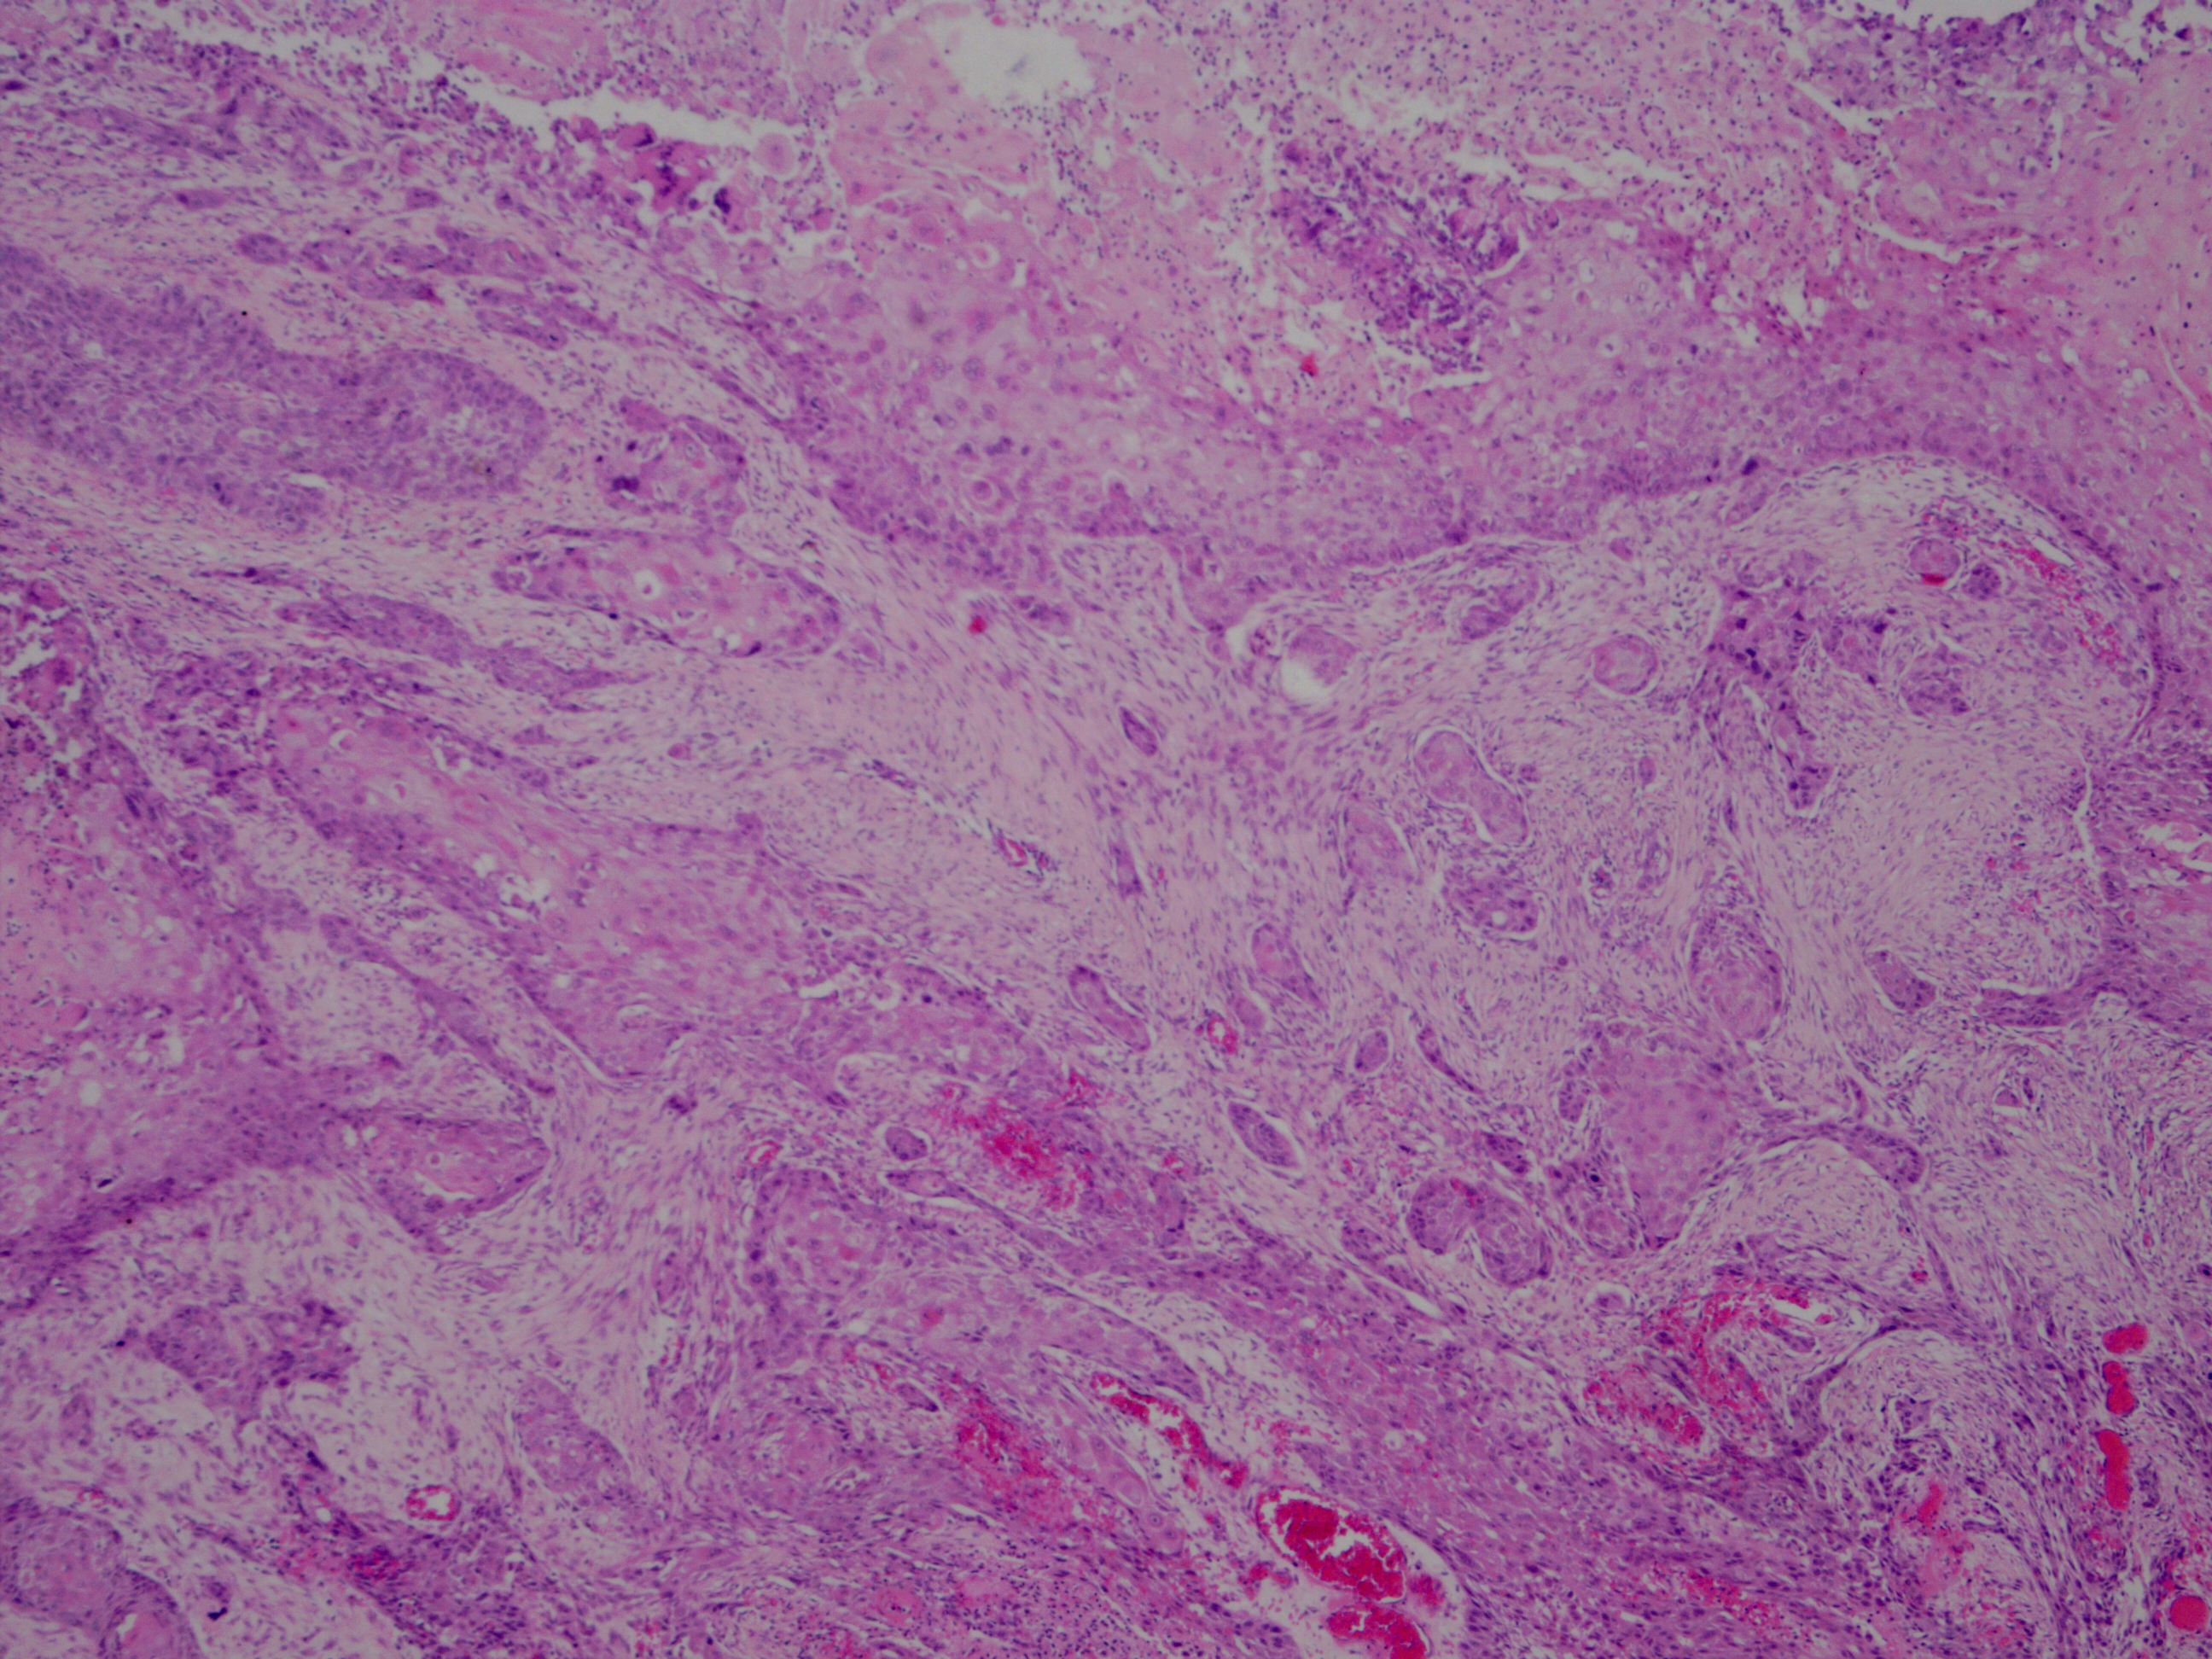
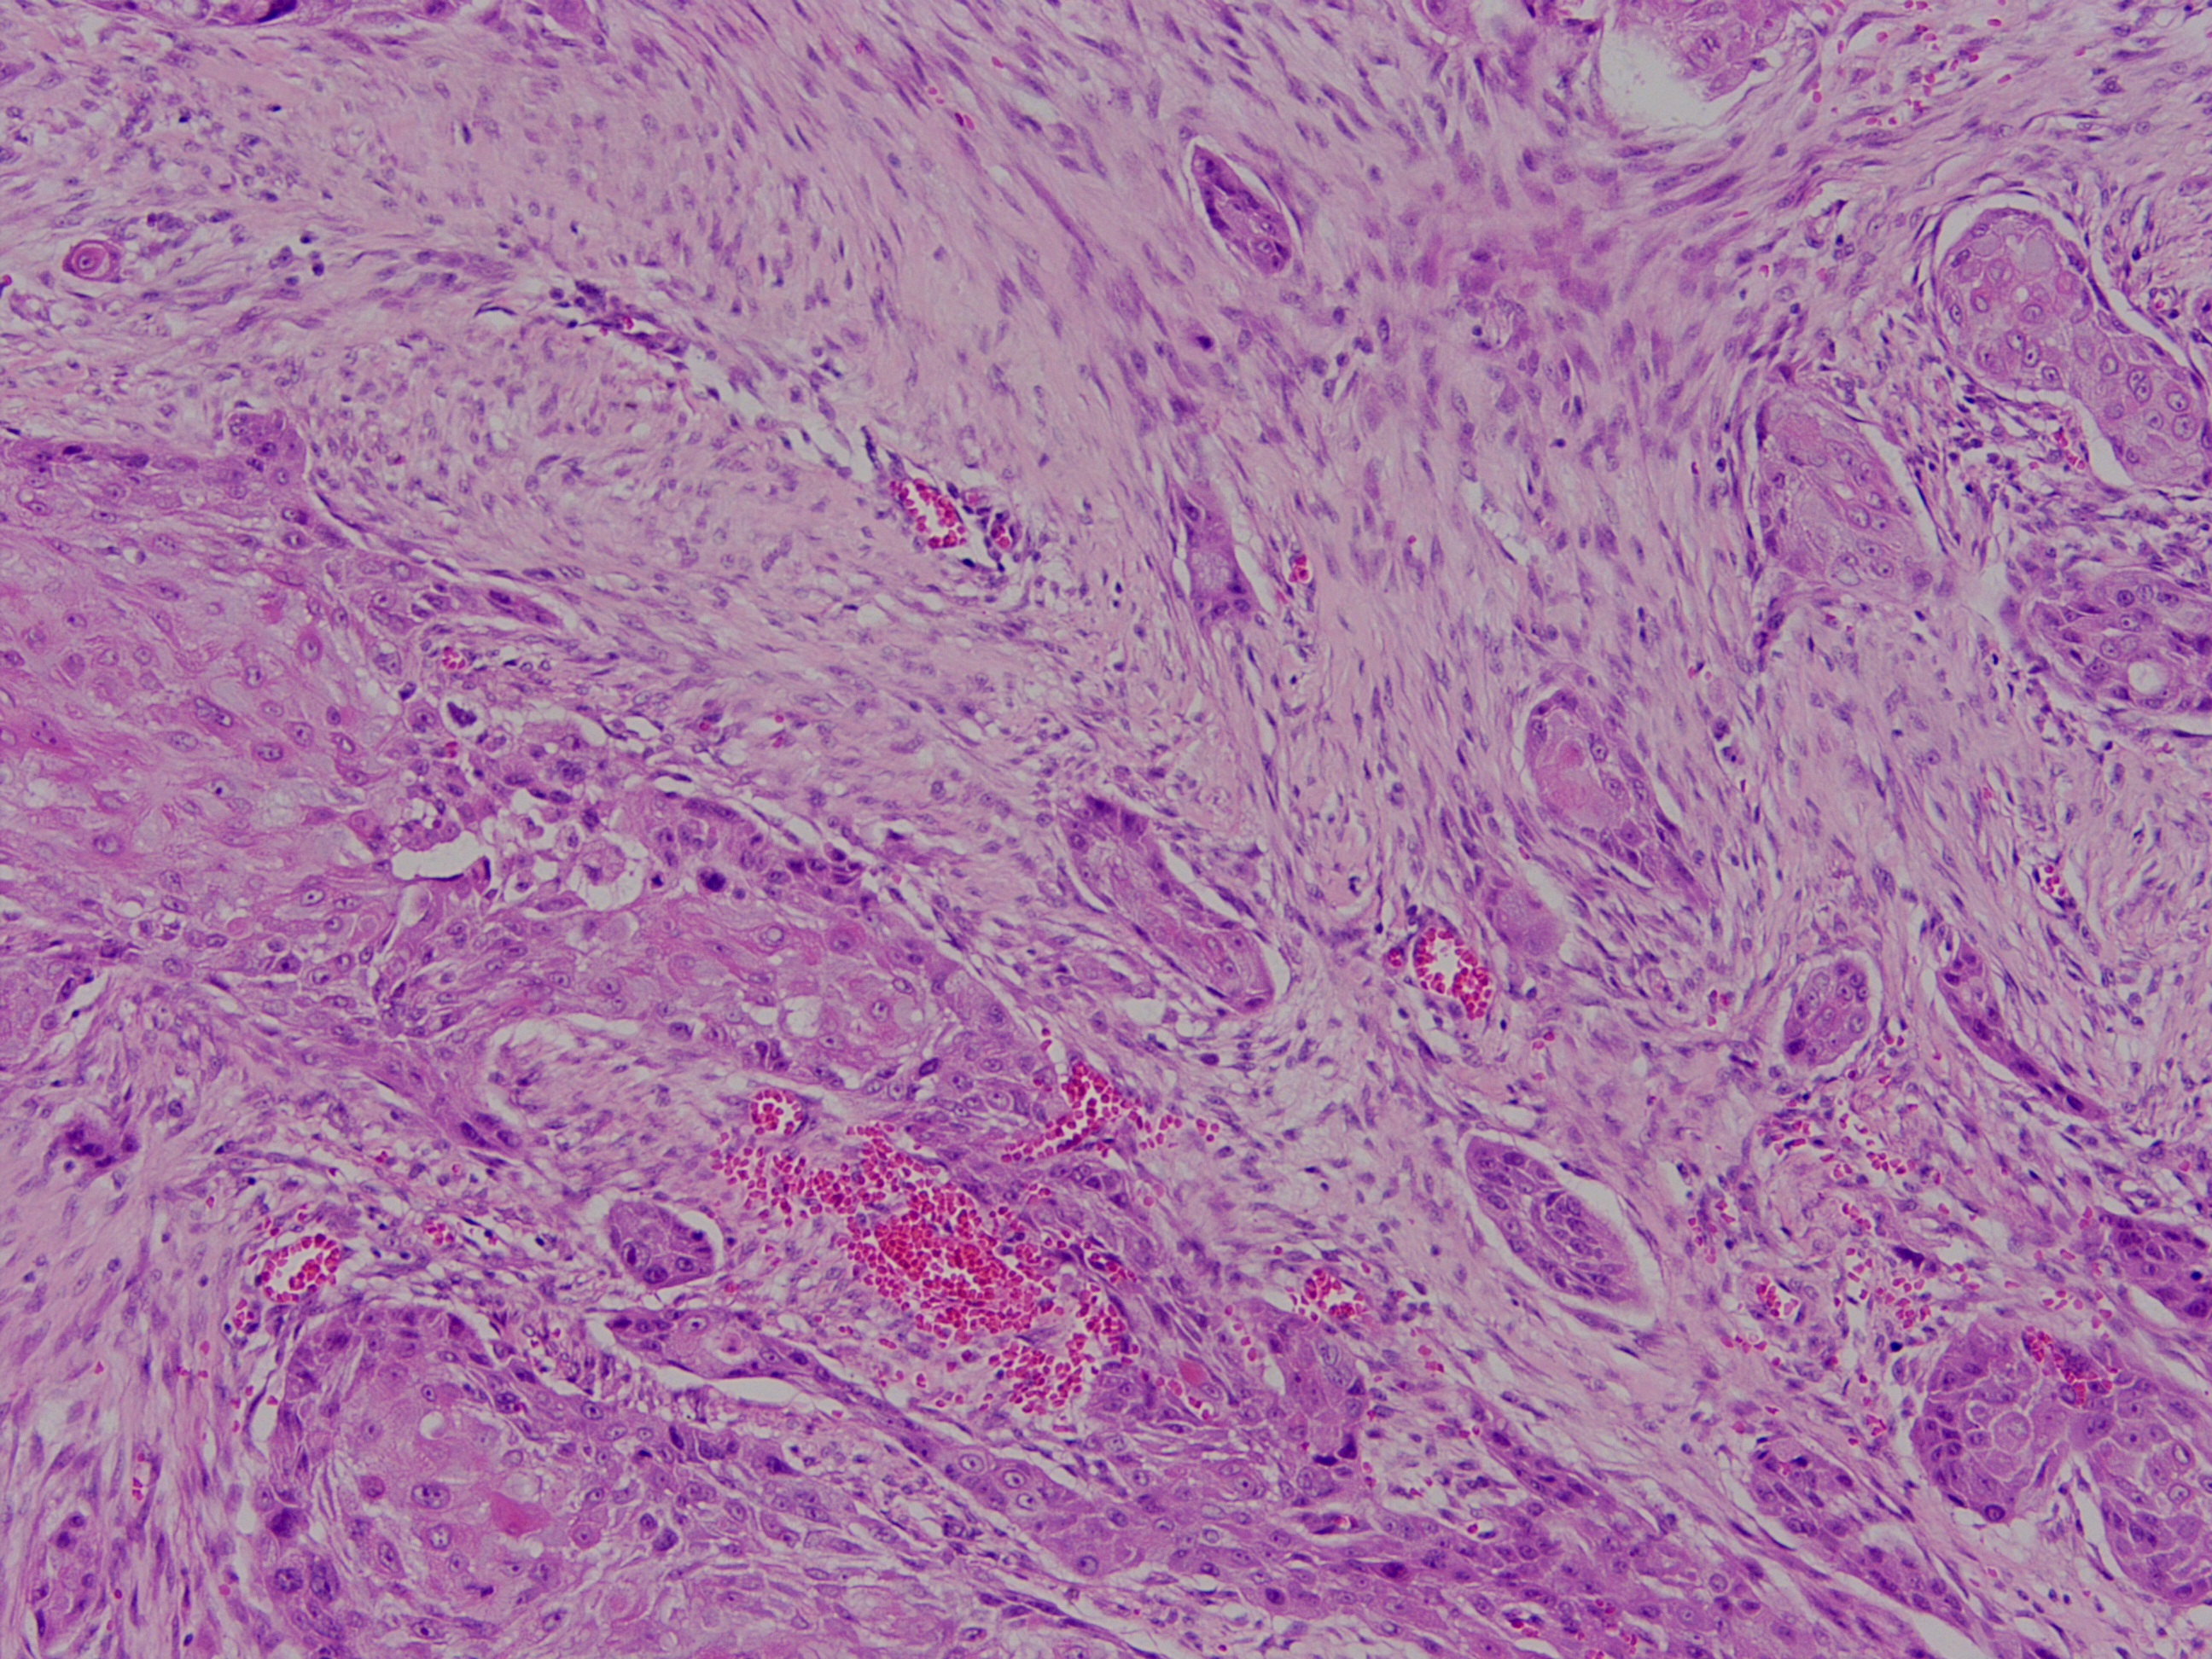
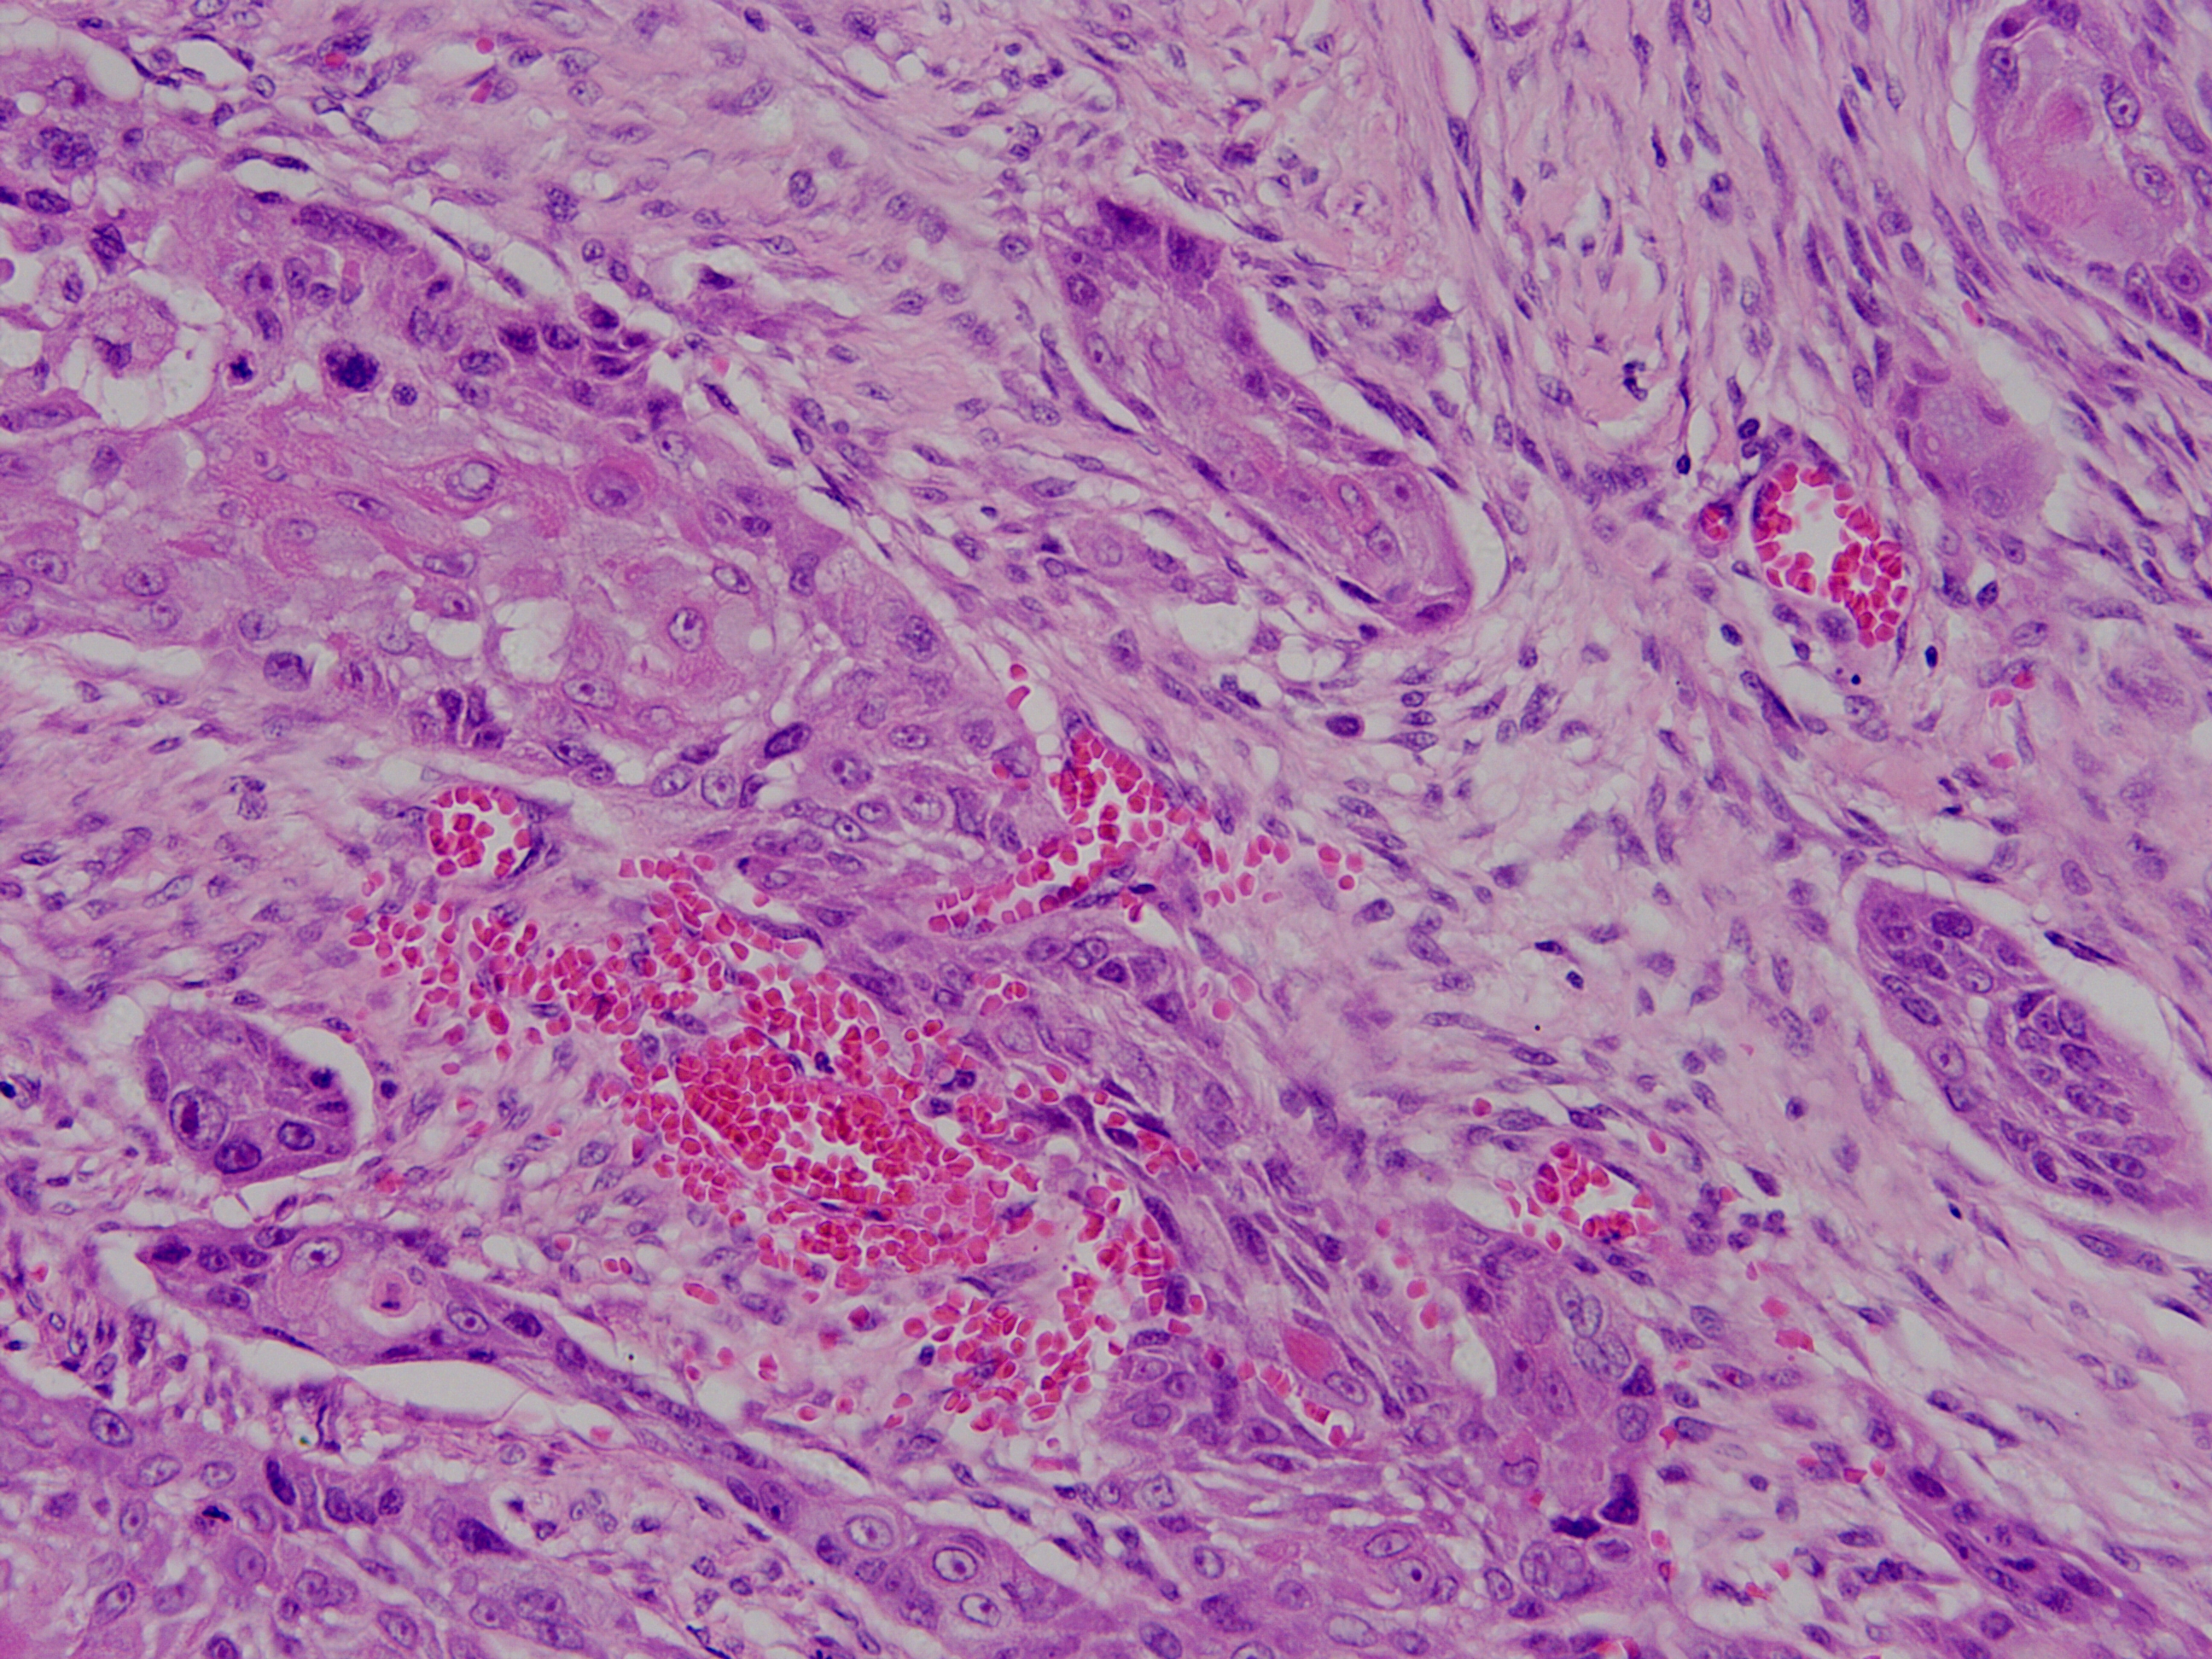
Three microscope photos at ×40, ×100 and ×200, in that order: a lesion removed from the gingiva or jaw, stained with H&E, showing the core of the tumor.
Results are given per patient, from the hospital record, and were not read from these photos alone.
{
  "diagnosis": "oral squamous cell carcinoma",
  "differentiation": "moderately differentiated",
  "recorded_in_chart": {
    "perineural_invasion": false,
    "vascular_invasion": true,
    "lymph_node_metastasis": true,
    "surgical_margin": "negative"
  }
}